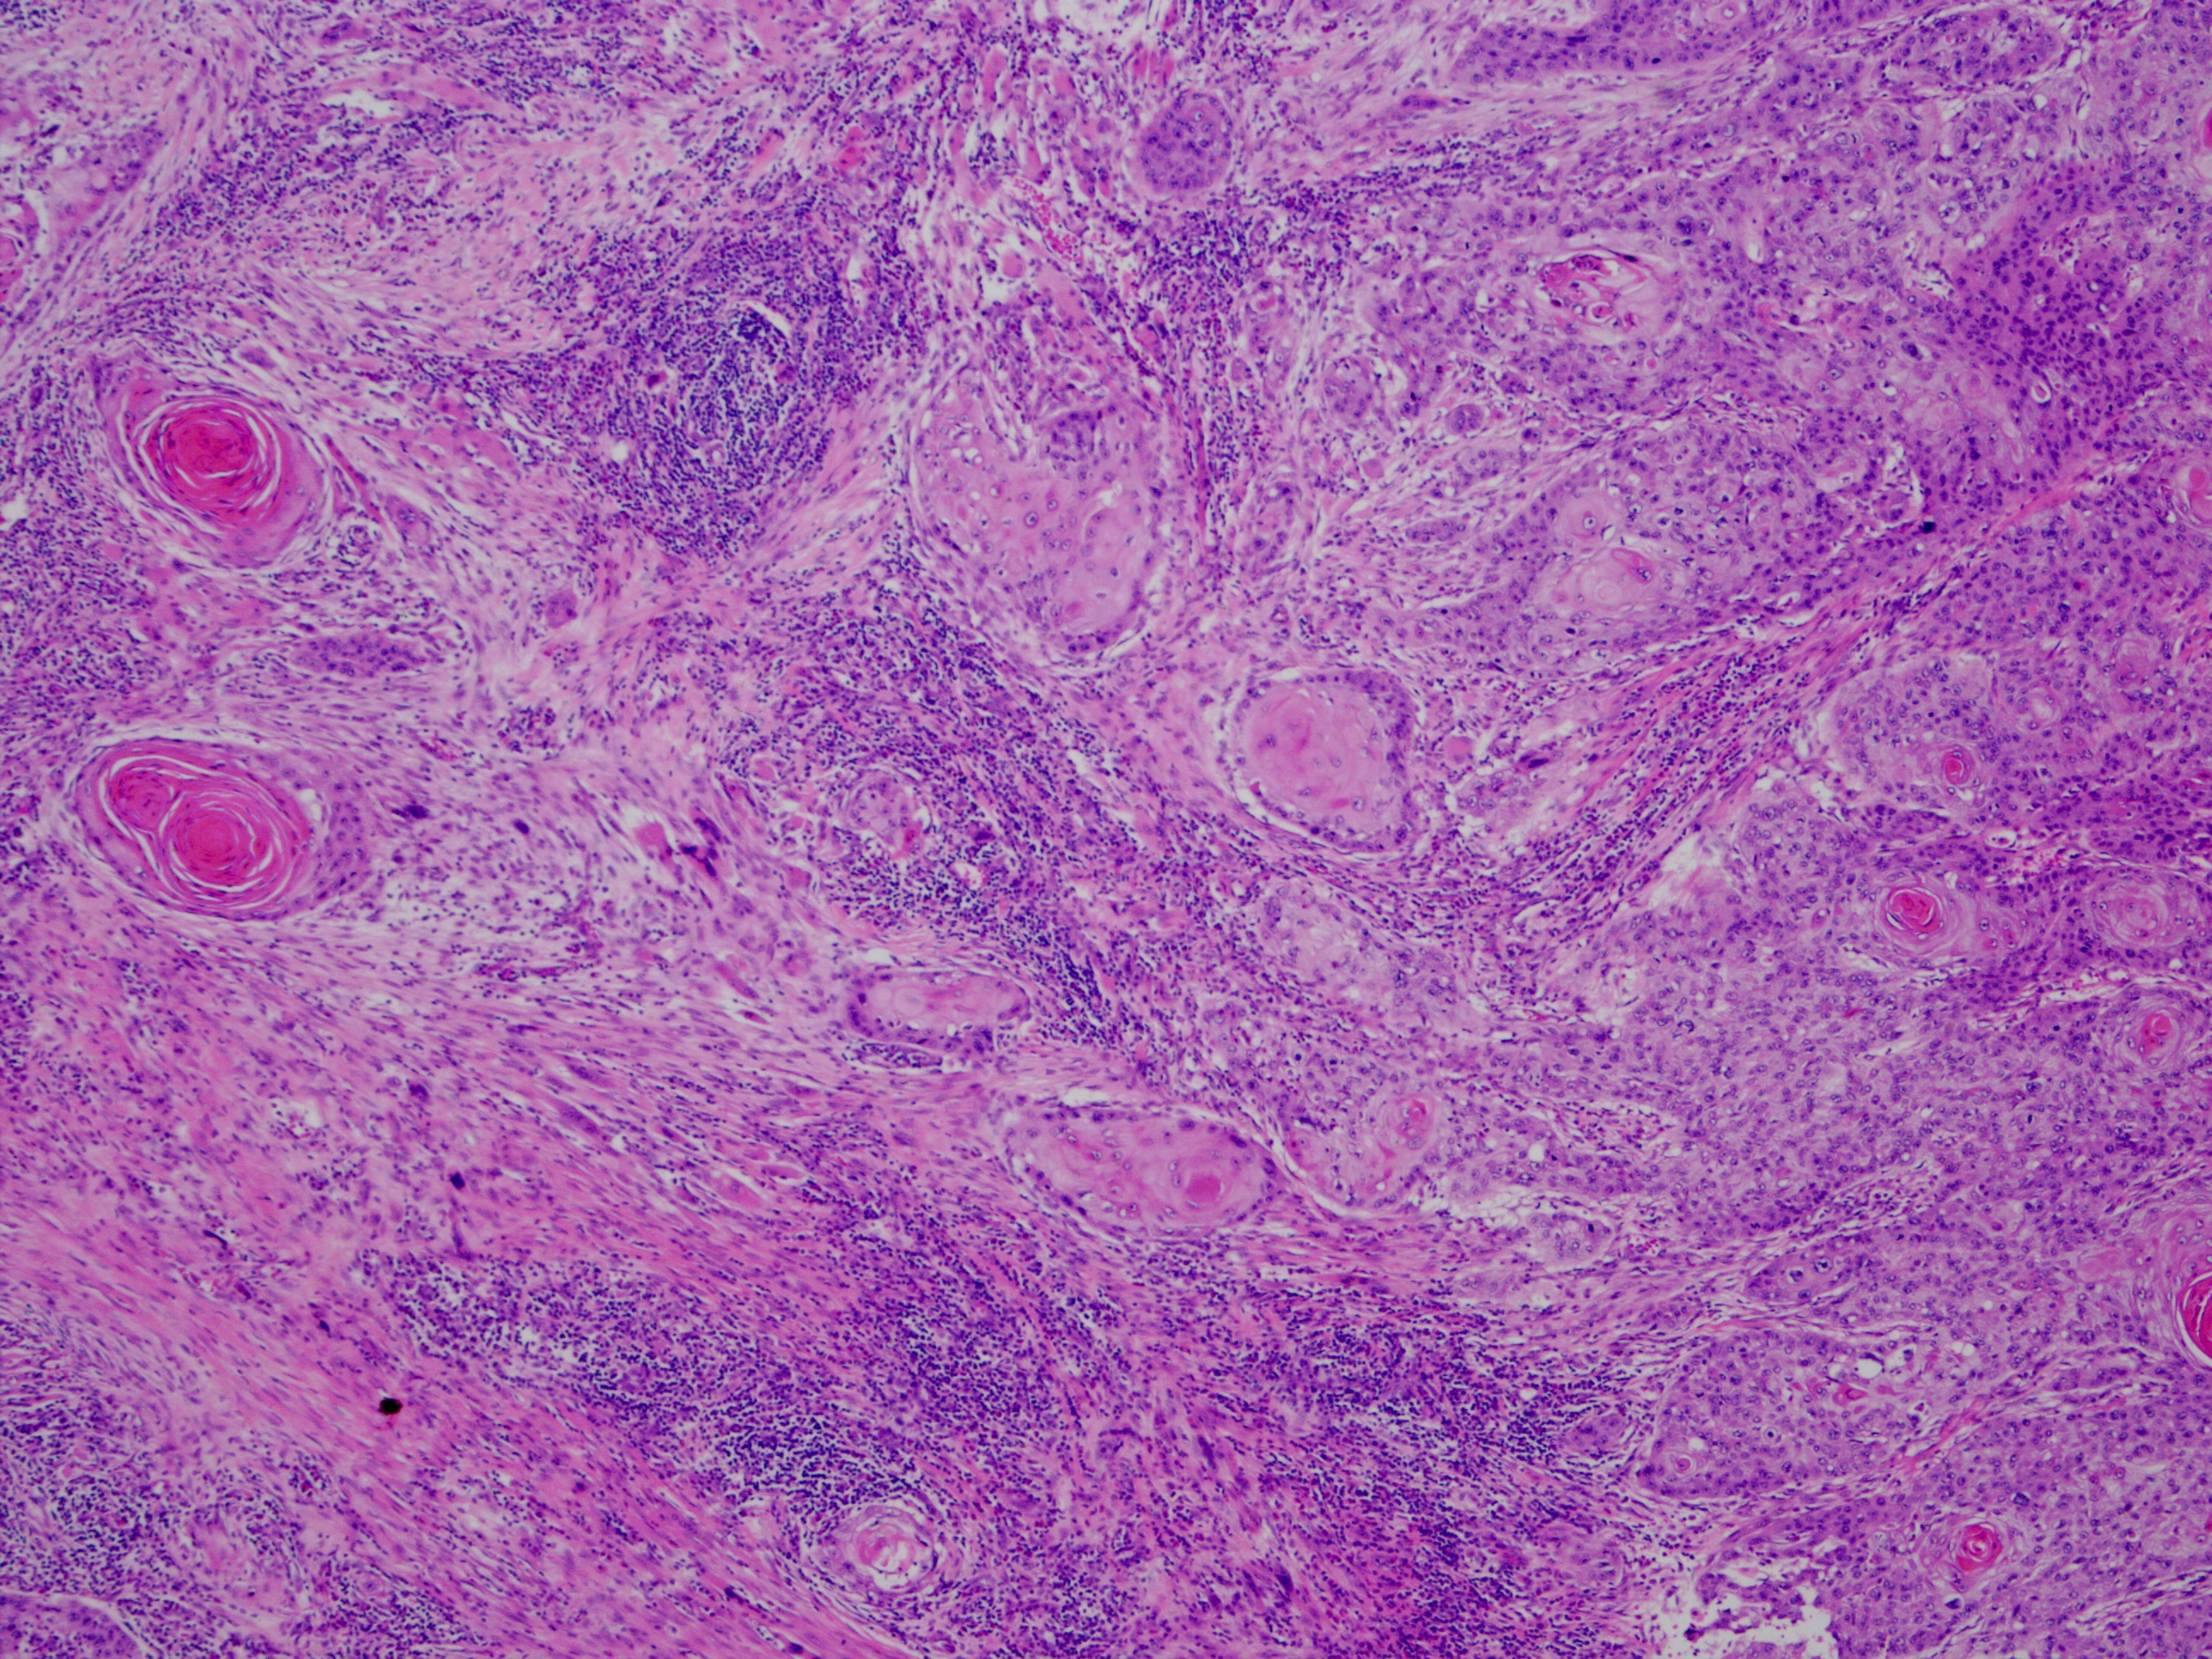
View 1: original magnification x40.
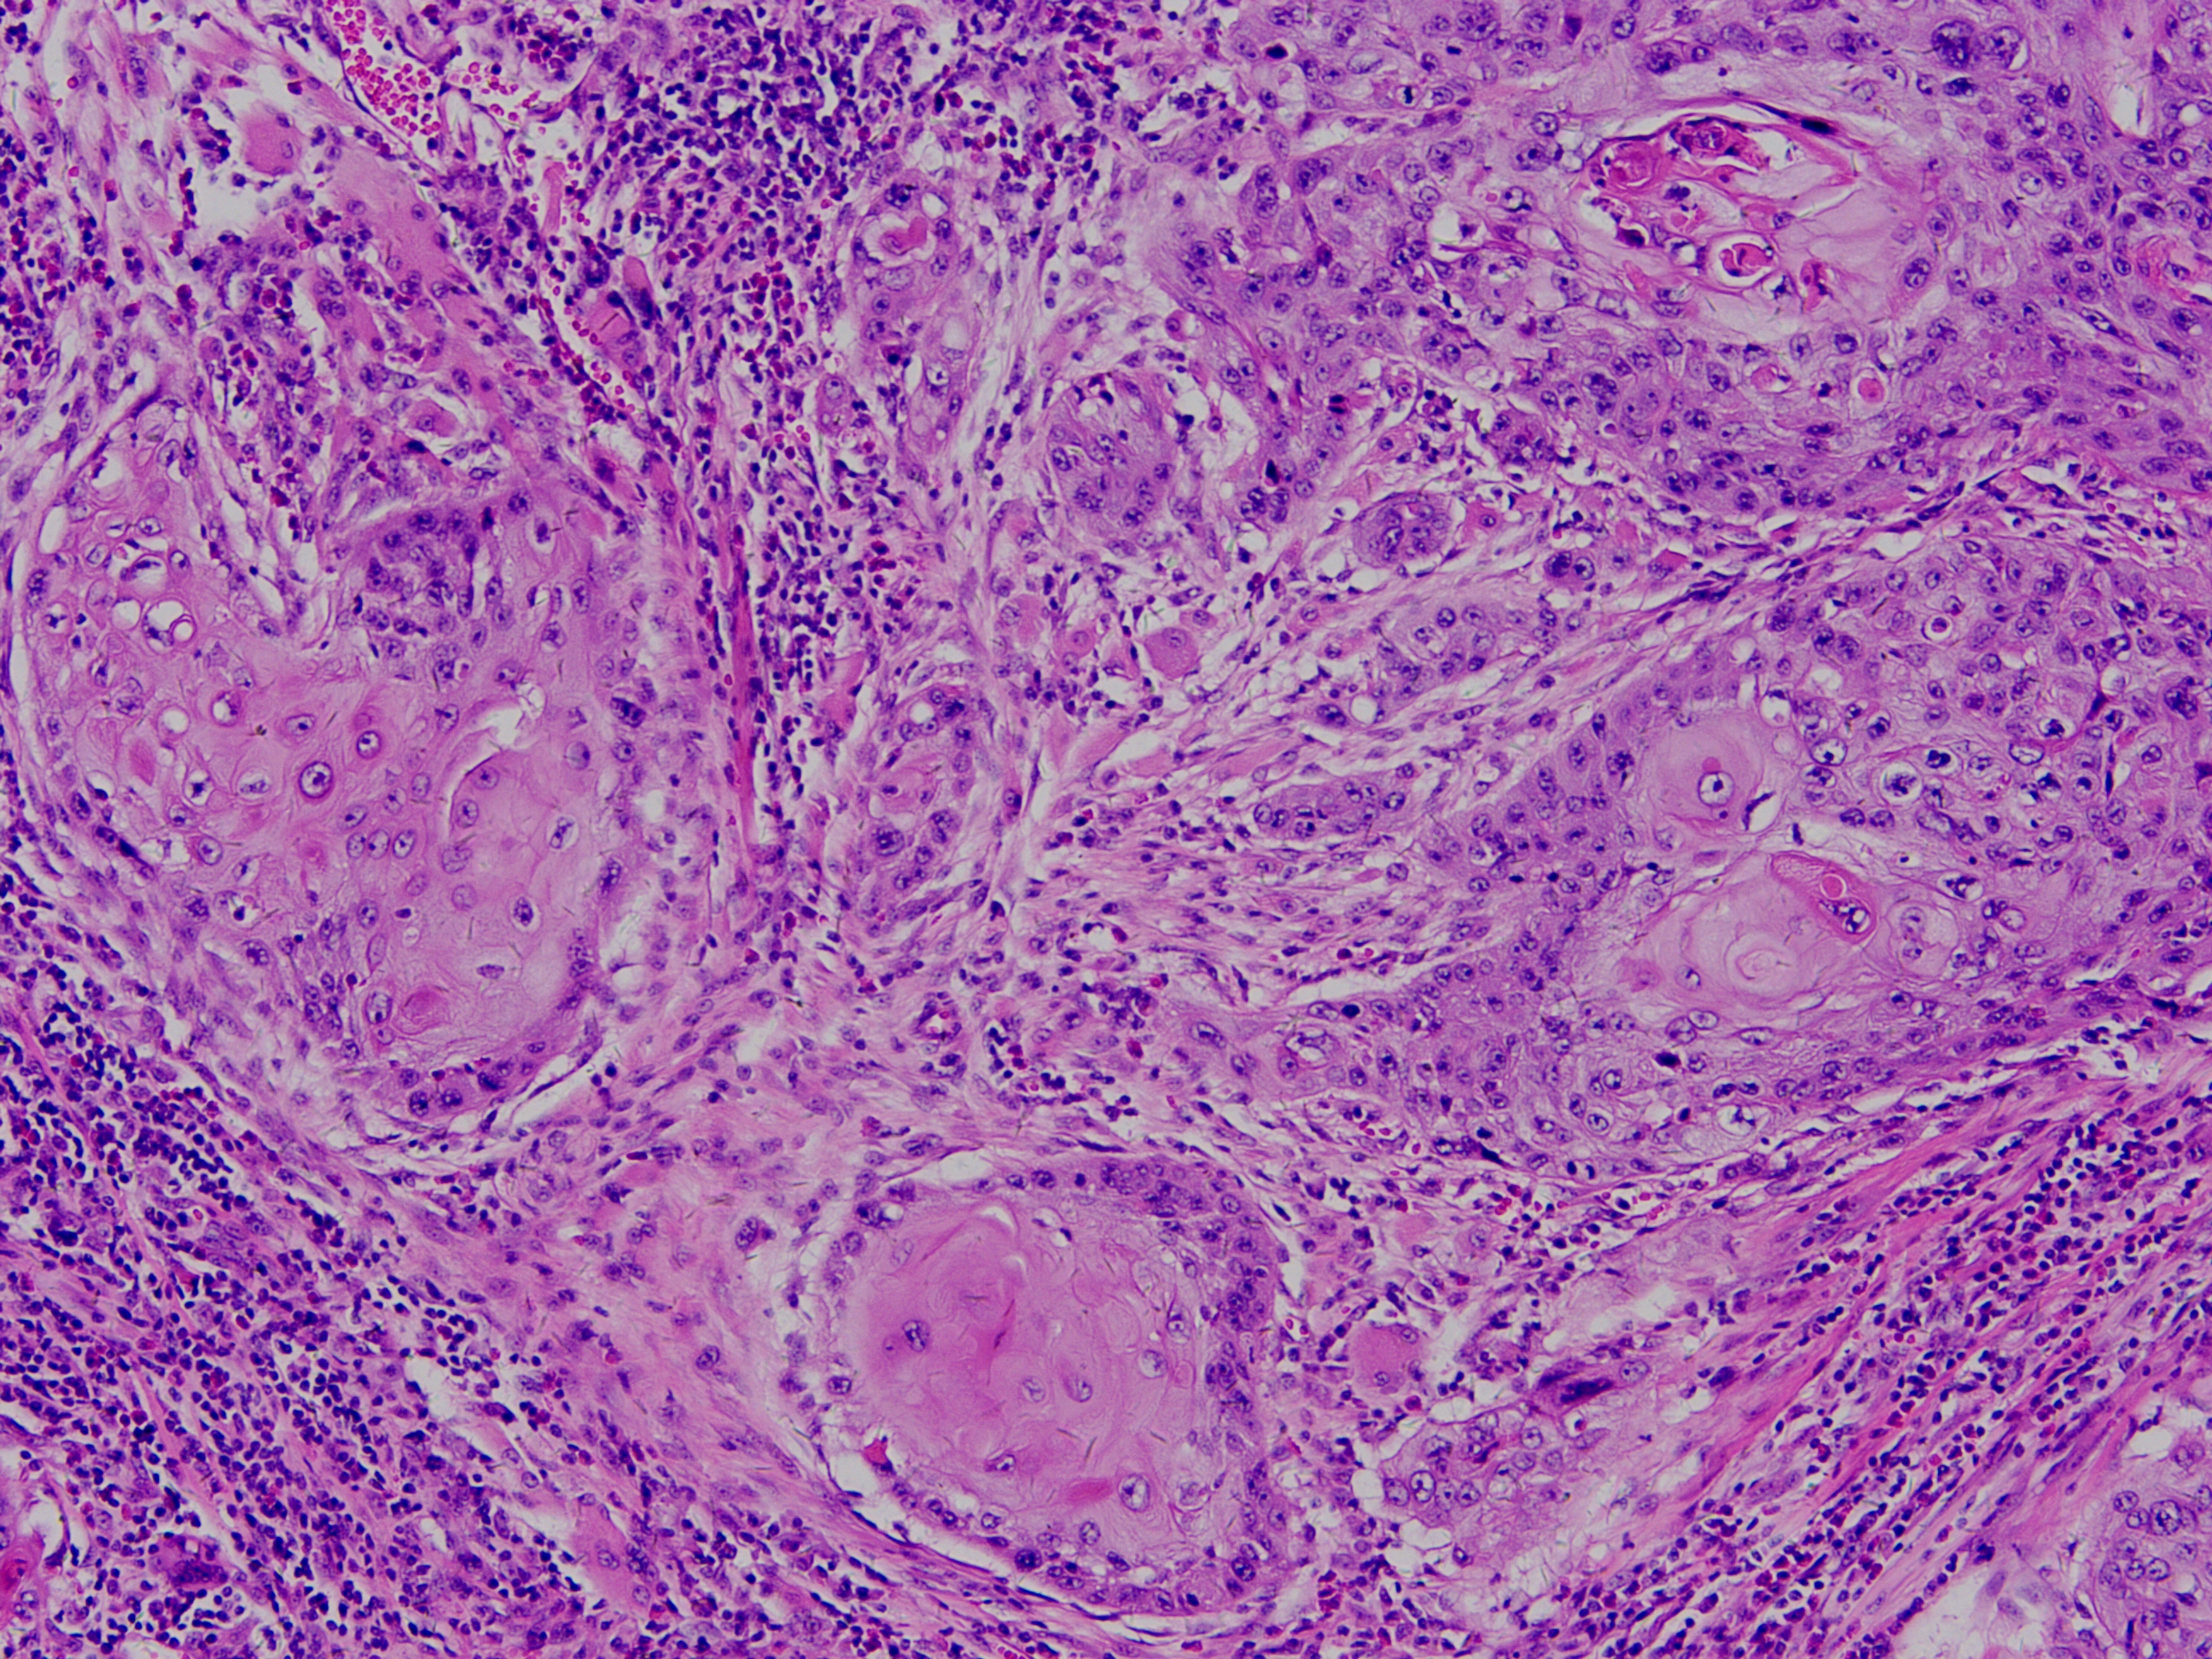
View 2: original magnification x100.
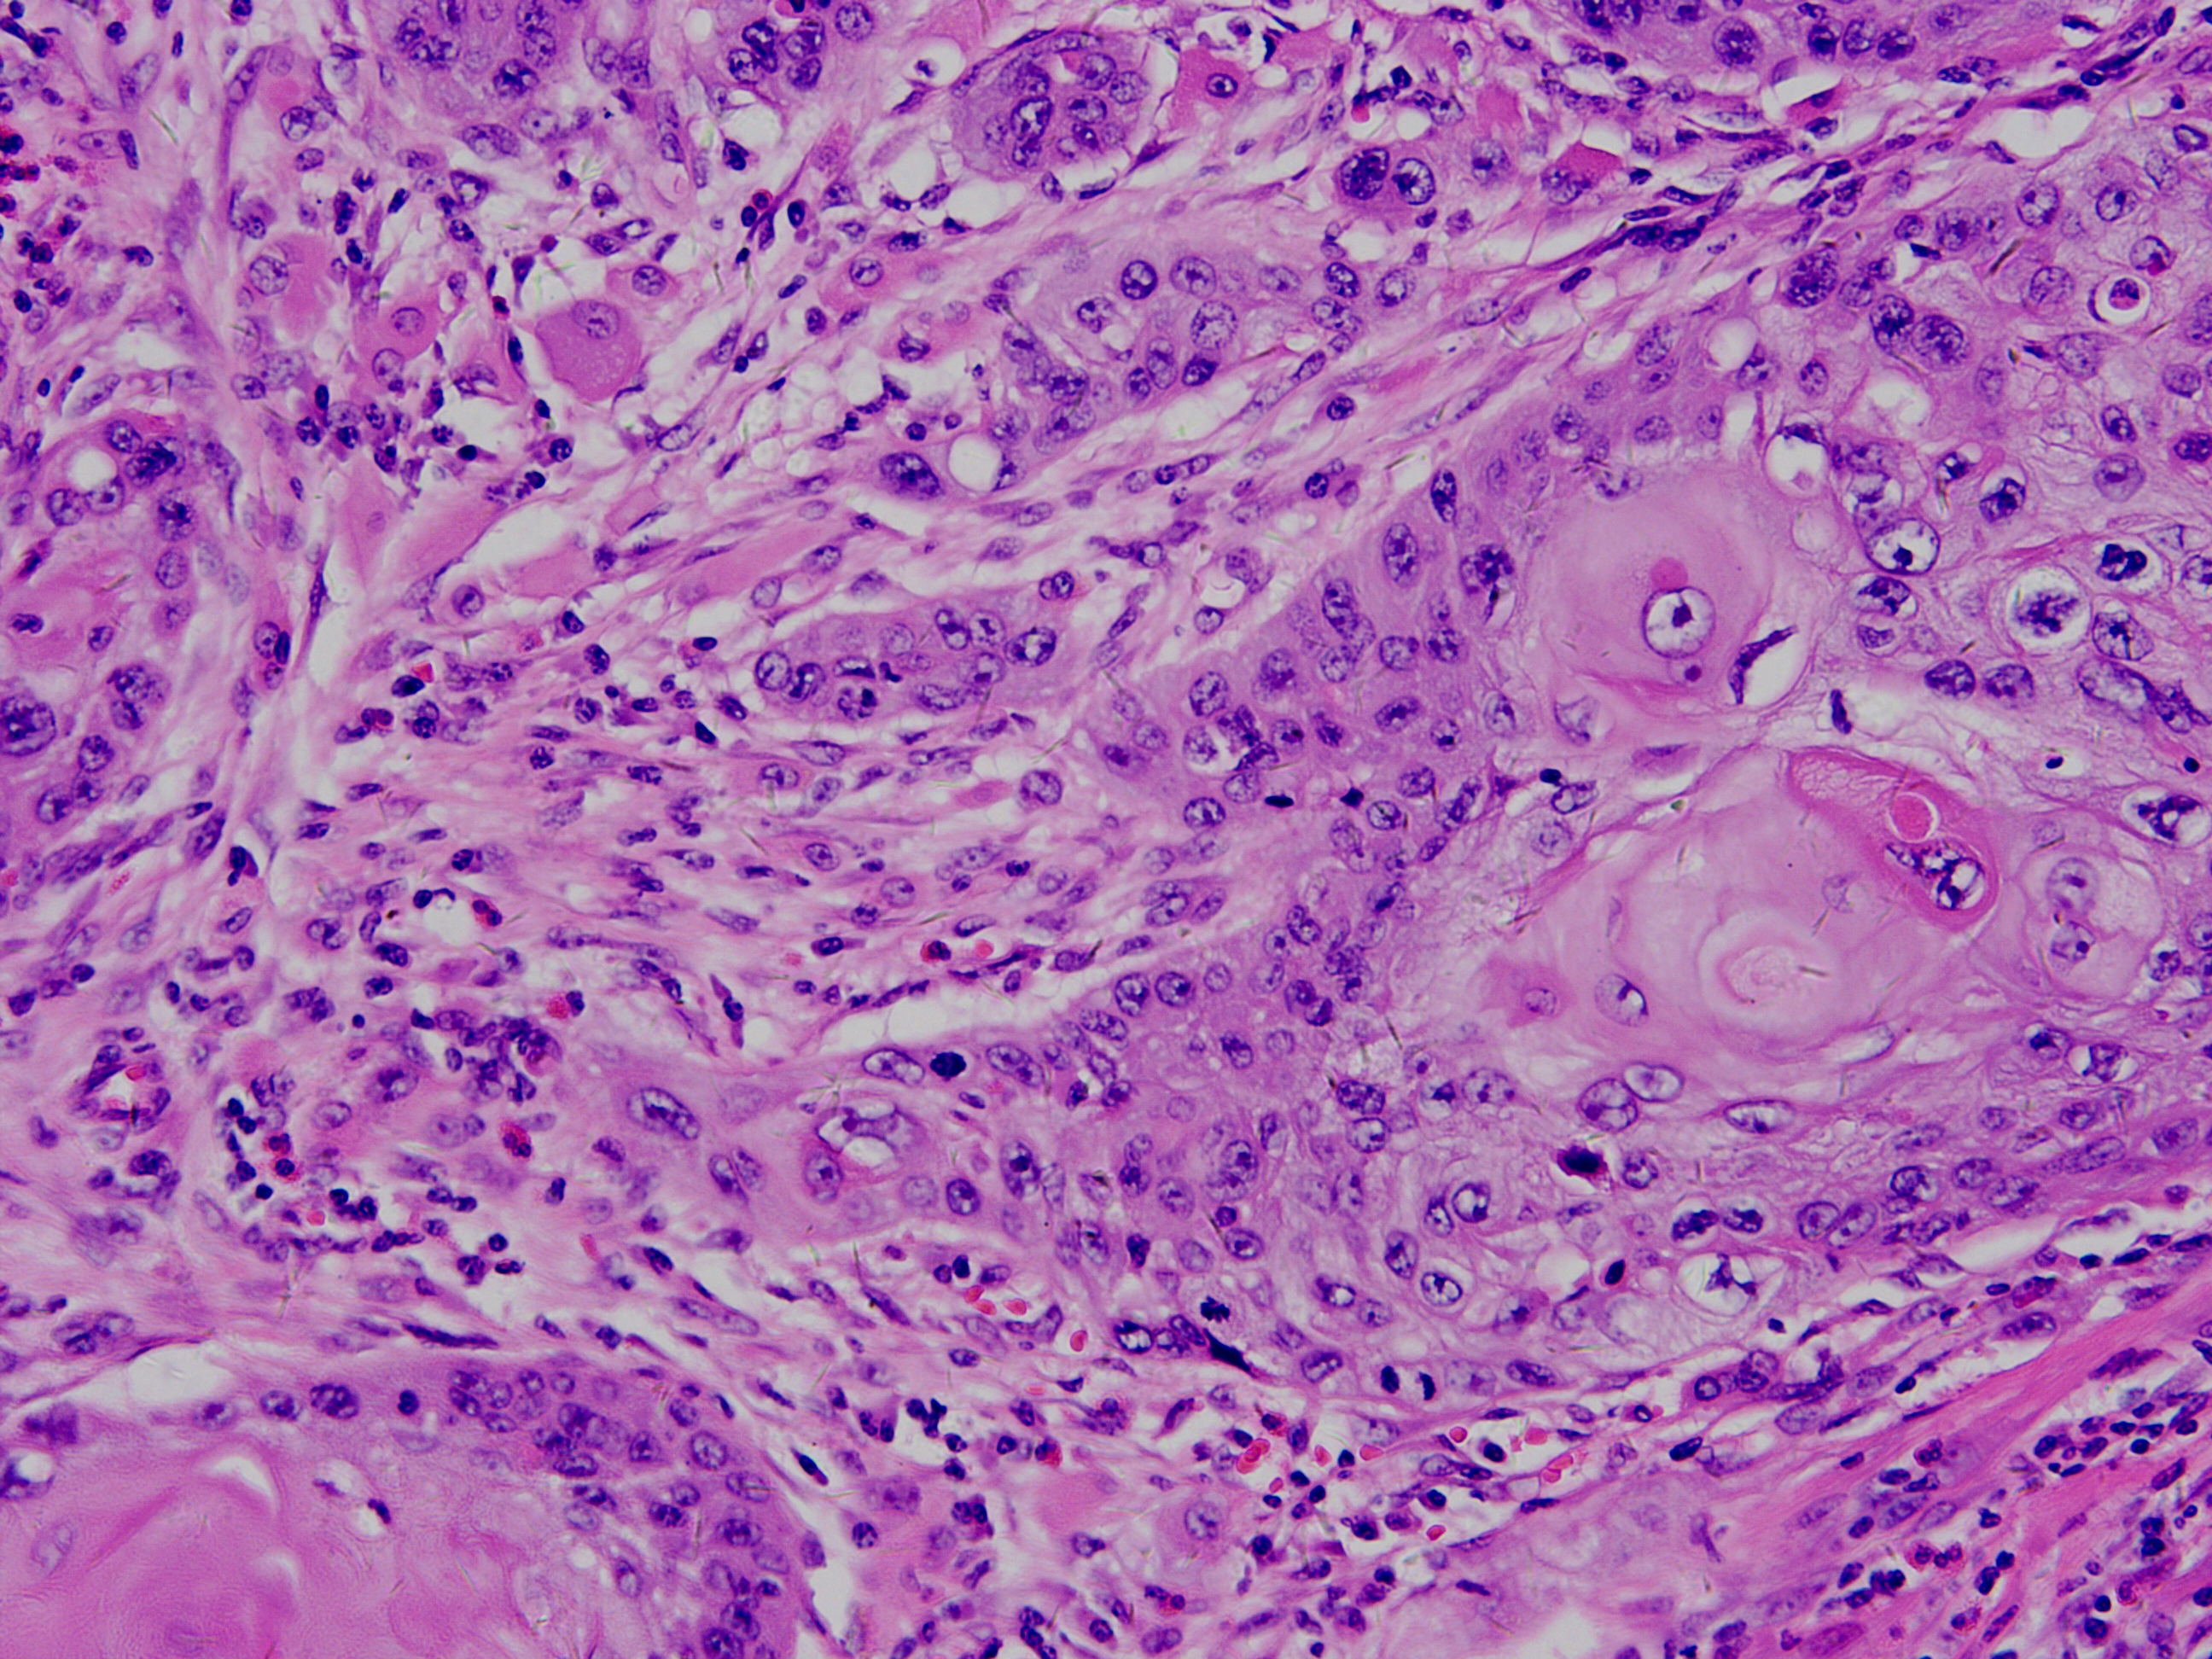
View 3: original magnification x200.
H&E-stained tissue from a patient who had surgery for a lesion of the gingiva or jaw. The photos show the tumor core.
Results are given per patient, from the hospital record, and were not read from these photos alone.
Diagnosis: squamous cell carcinoma
Histologic grade: moderately differentiated
Perineural invasion: yes
Vascular invasion: none recorded
Regional lymph node metastasis: yes
Surgical margin: clear of tumor